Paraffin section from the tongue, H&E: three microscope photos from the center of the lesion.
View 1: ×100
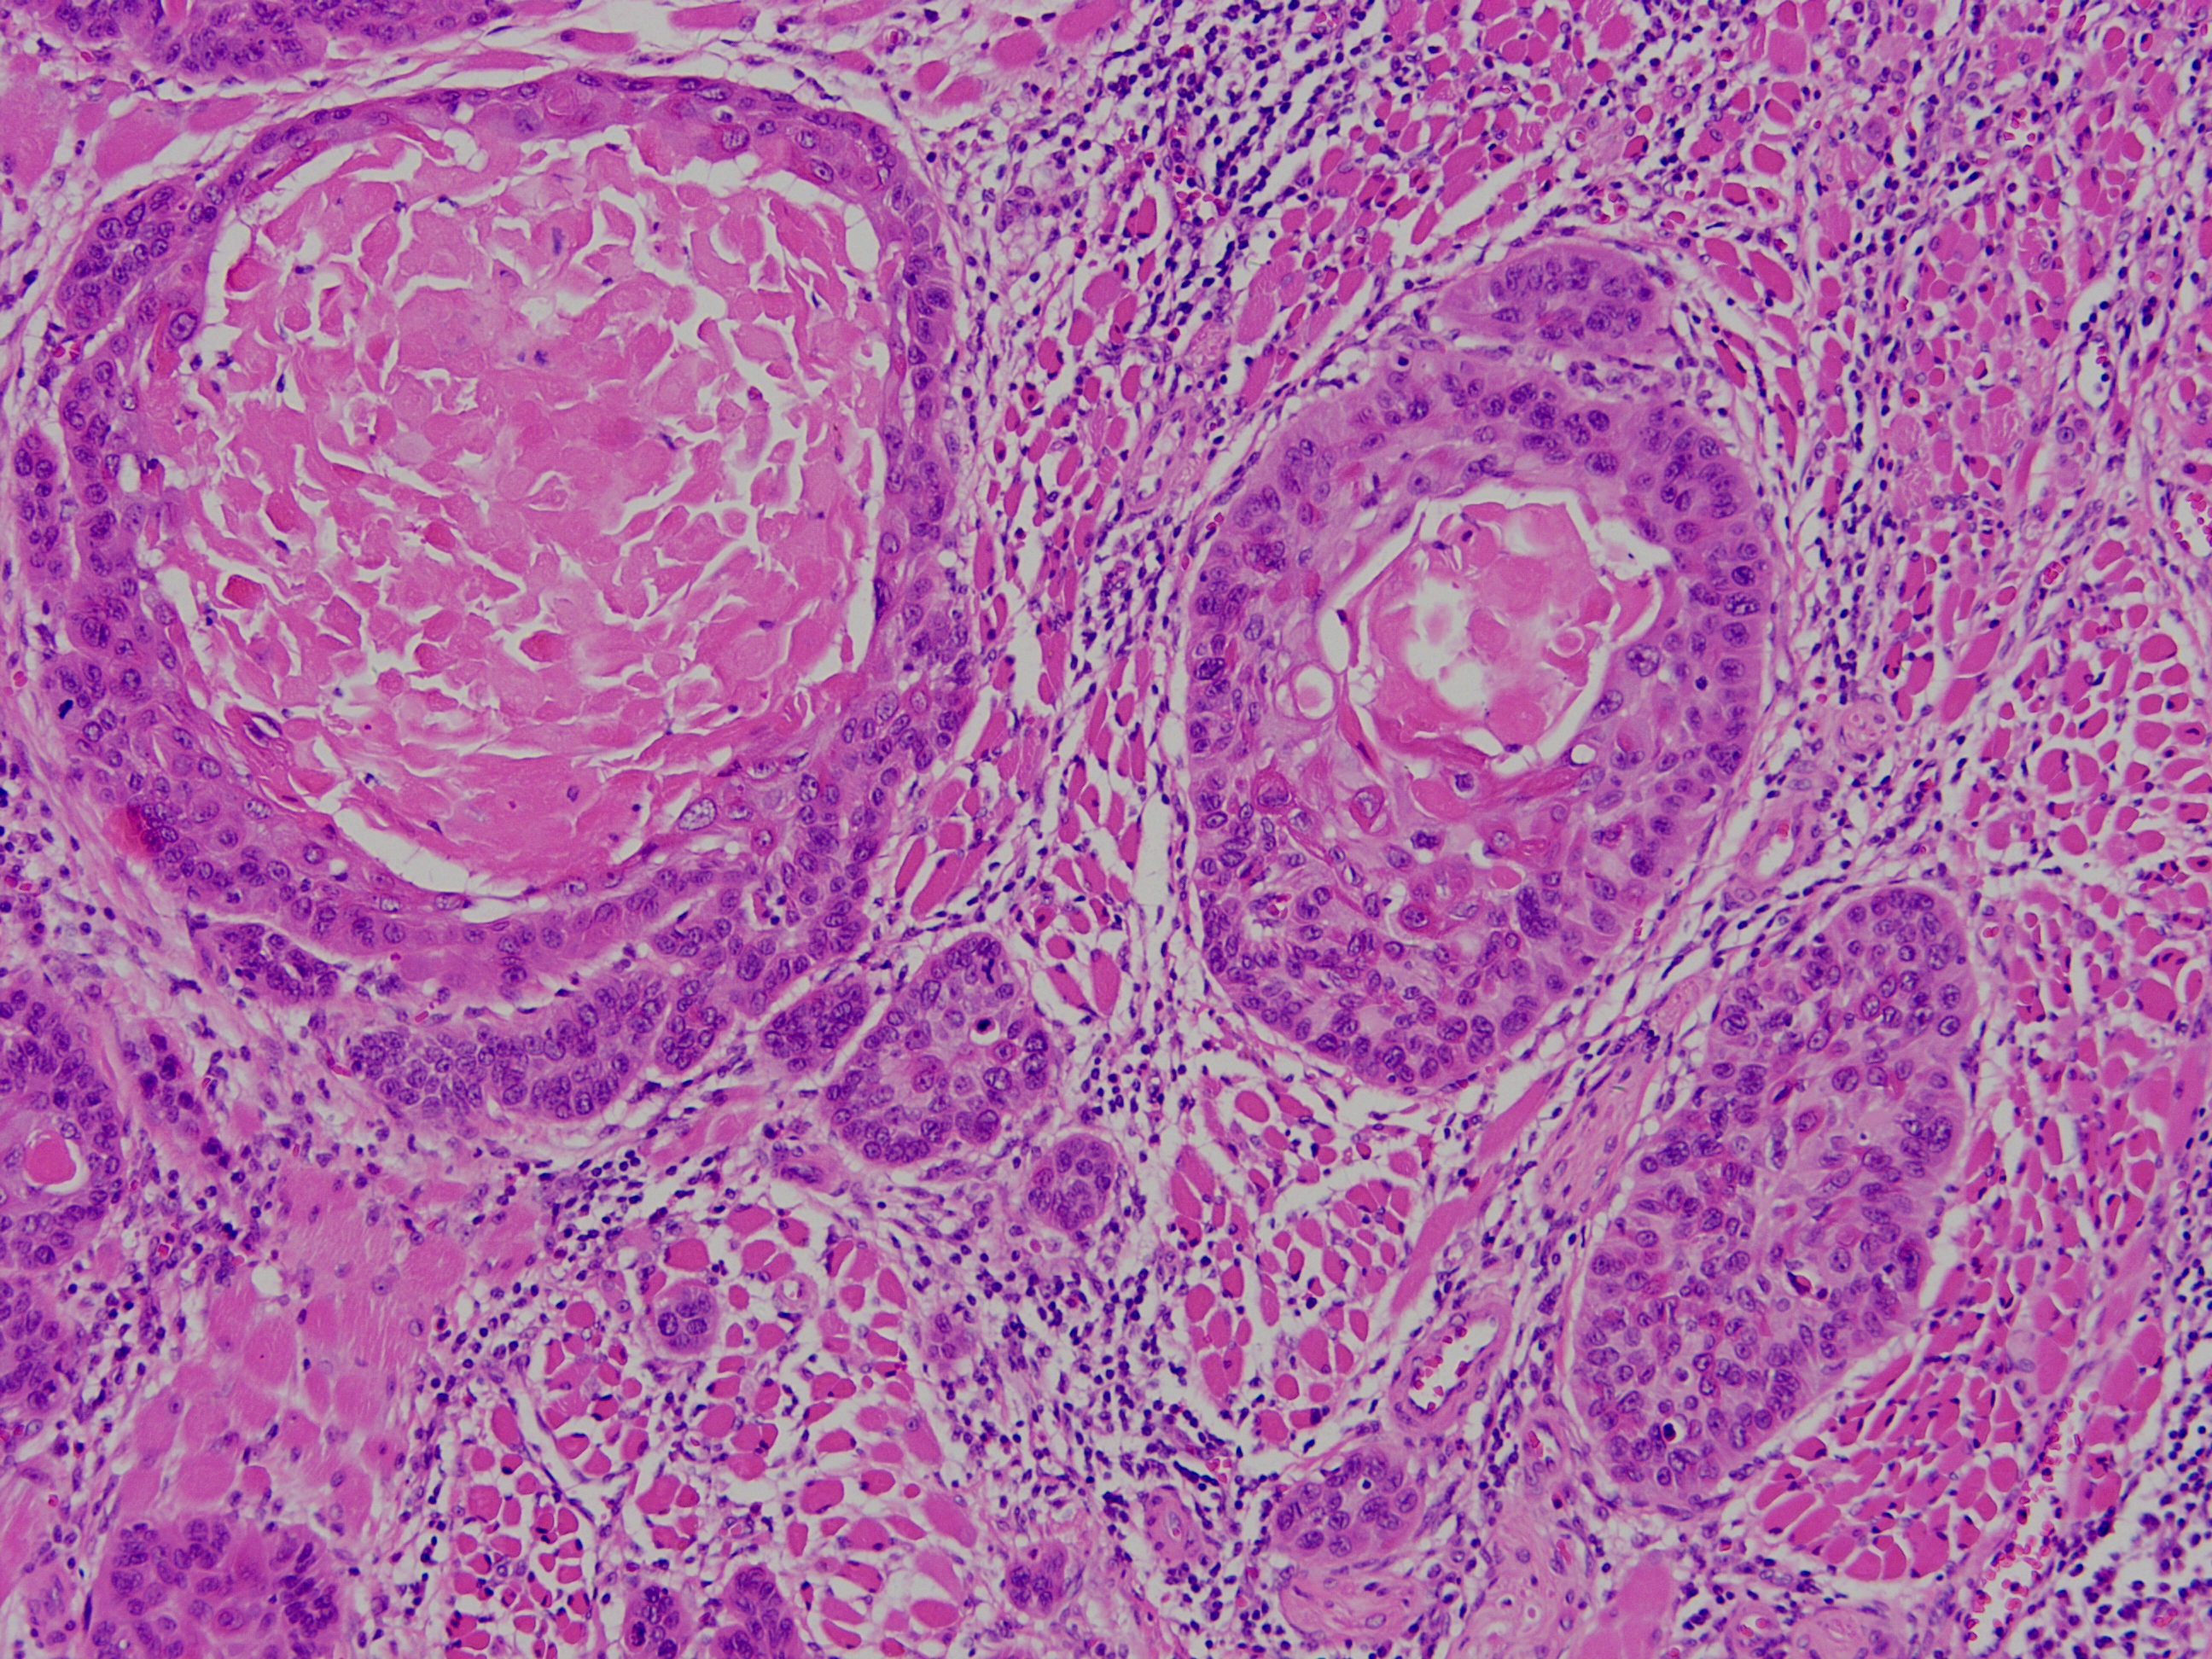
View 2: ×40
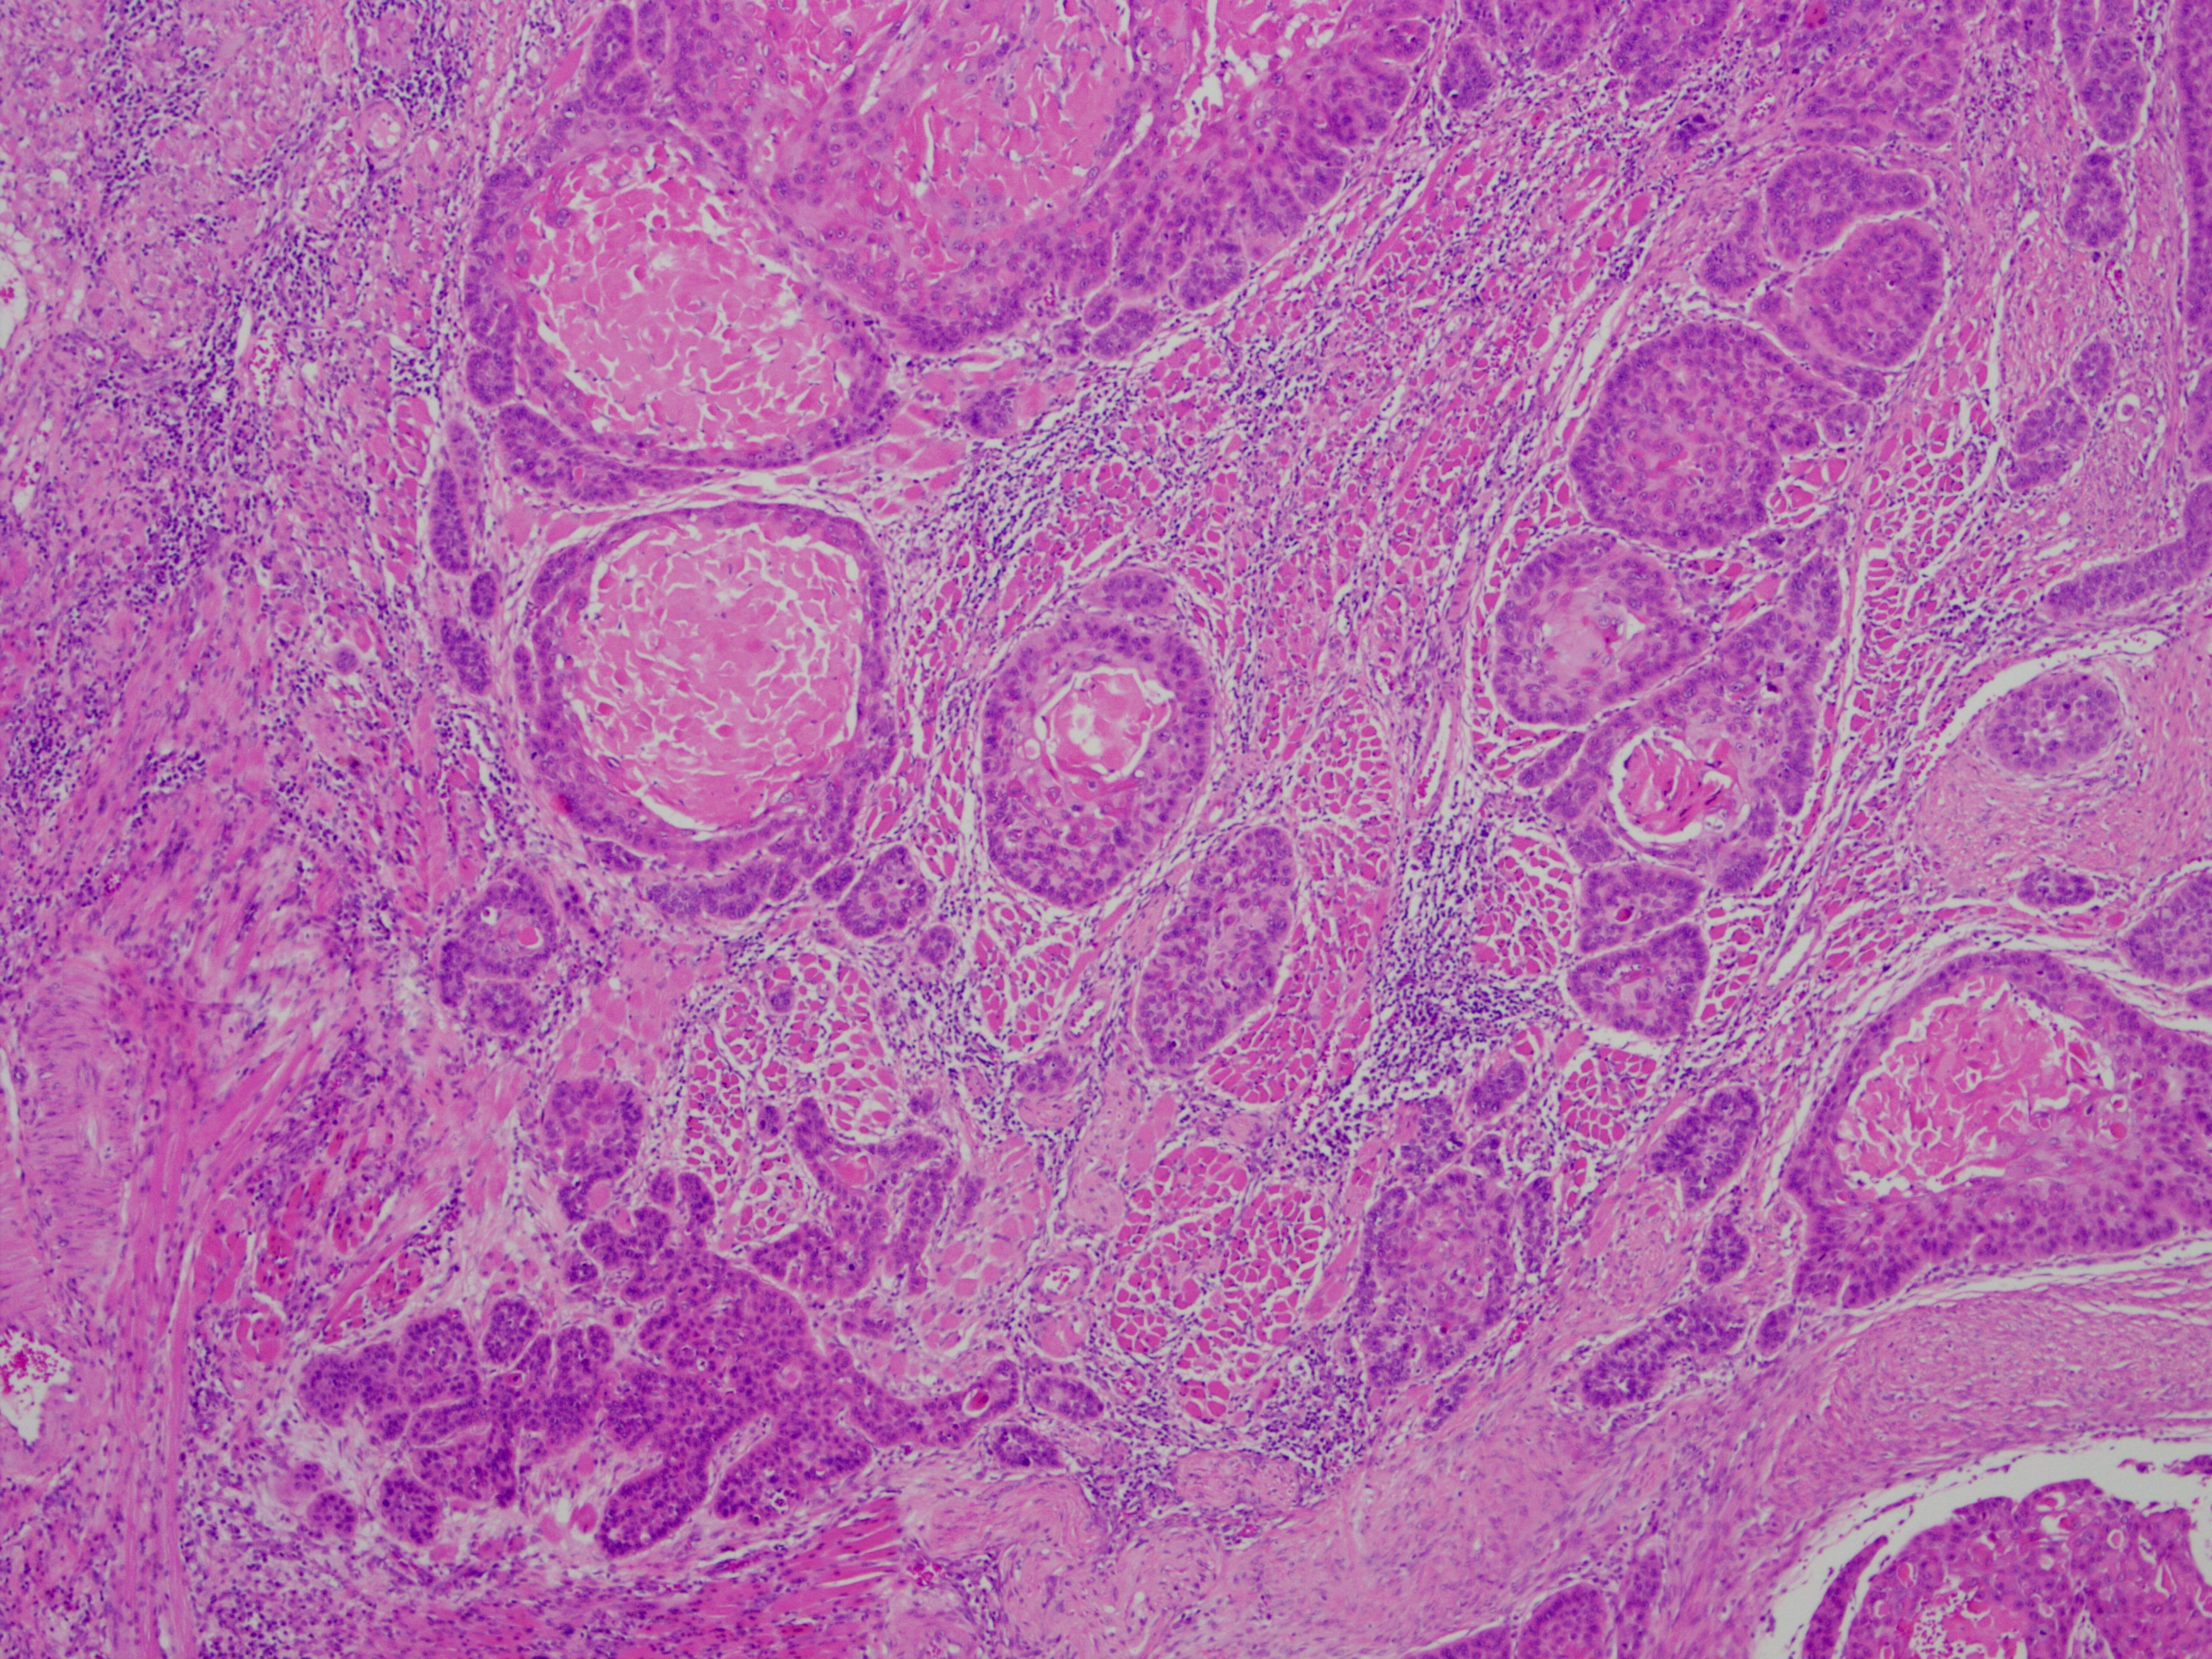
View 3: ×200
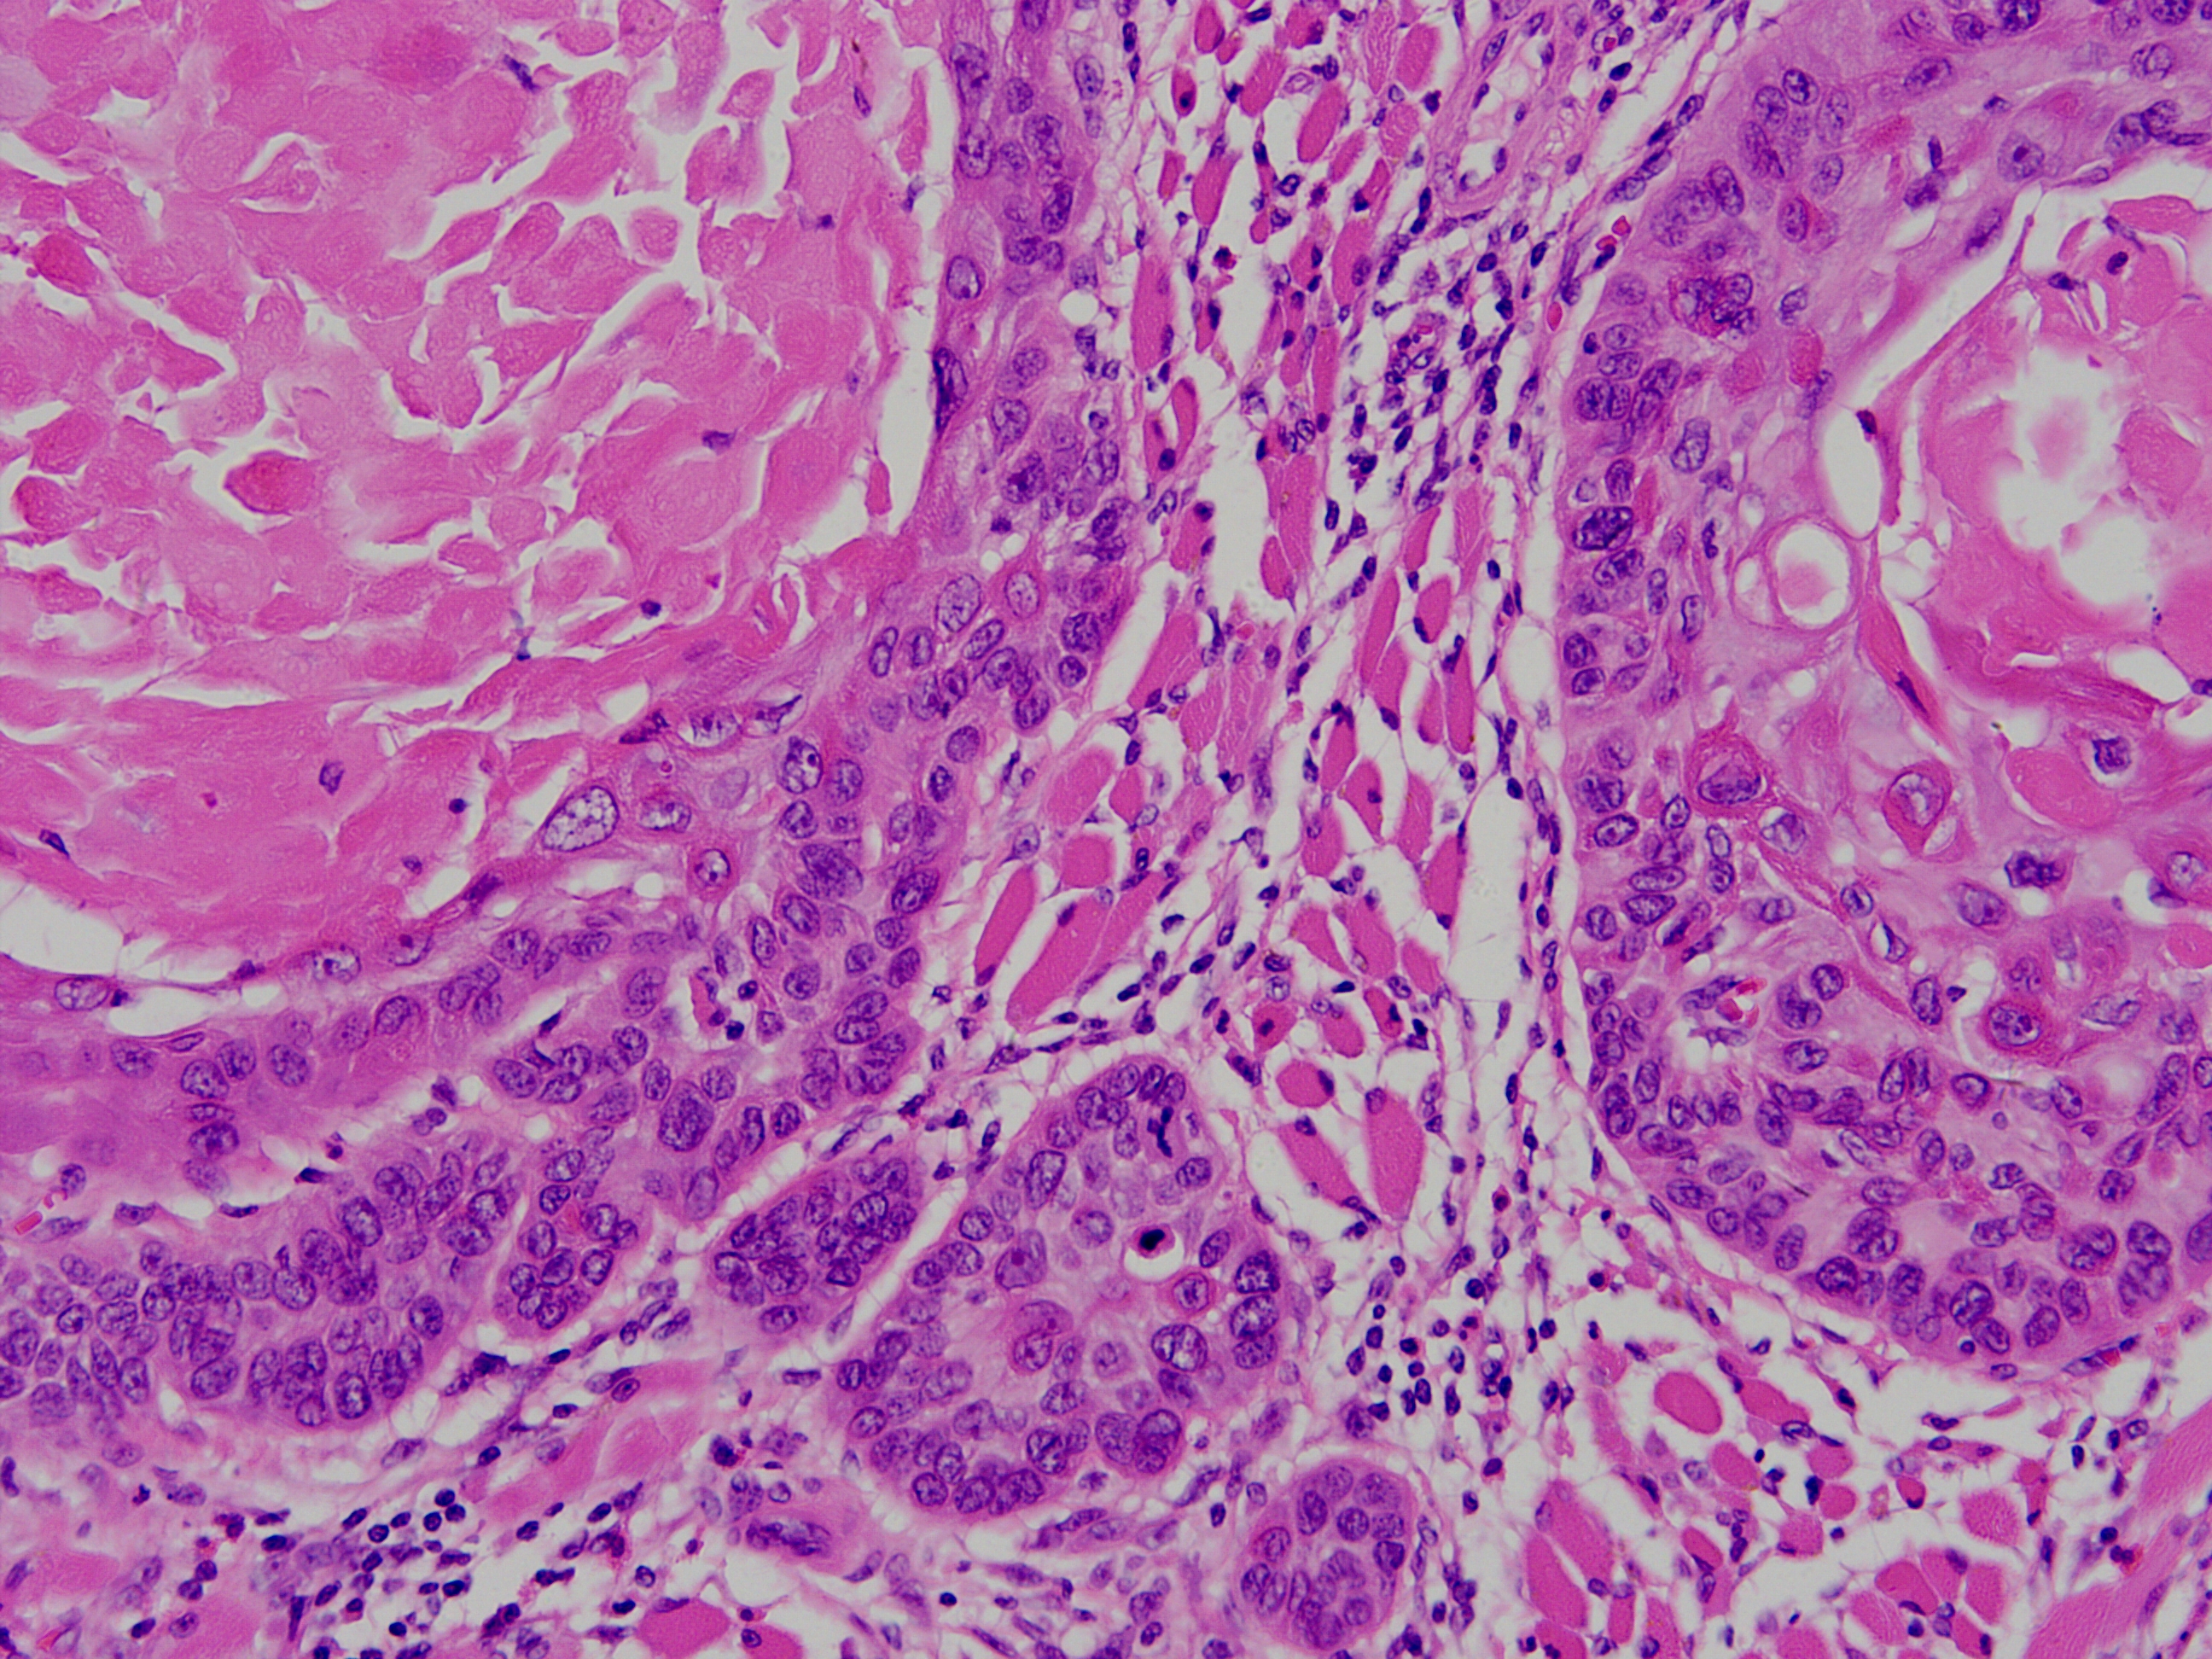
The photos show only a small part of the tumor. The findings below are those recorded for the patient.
Pathology gave a diagnosis of moderately differentiated oral squamous cell carcinoma. The patient's record lists perineural invasion (PNI). There is no record of intravascular tumor emboli or lymph node metastasis. The record gives the resection margin as negative.